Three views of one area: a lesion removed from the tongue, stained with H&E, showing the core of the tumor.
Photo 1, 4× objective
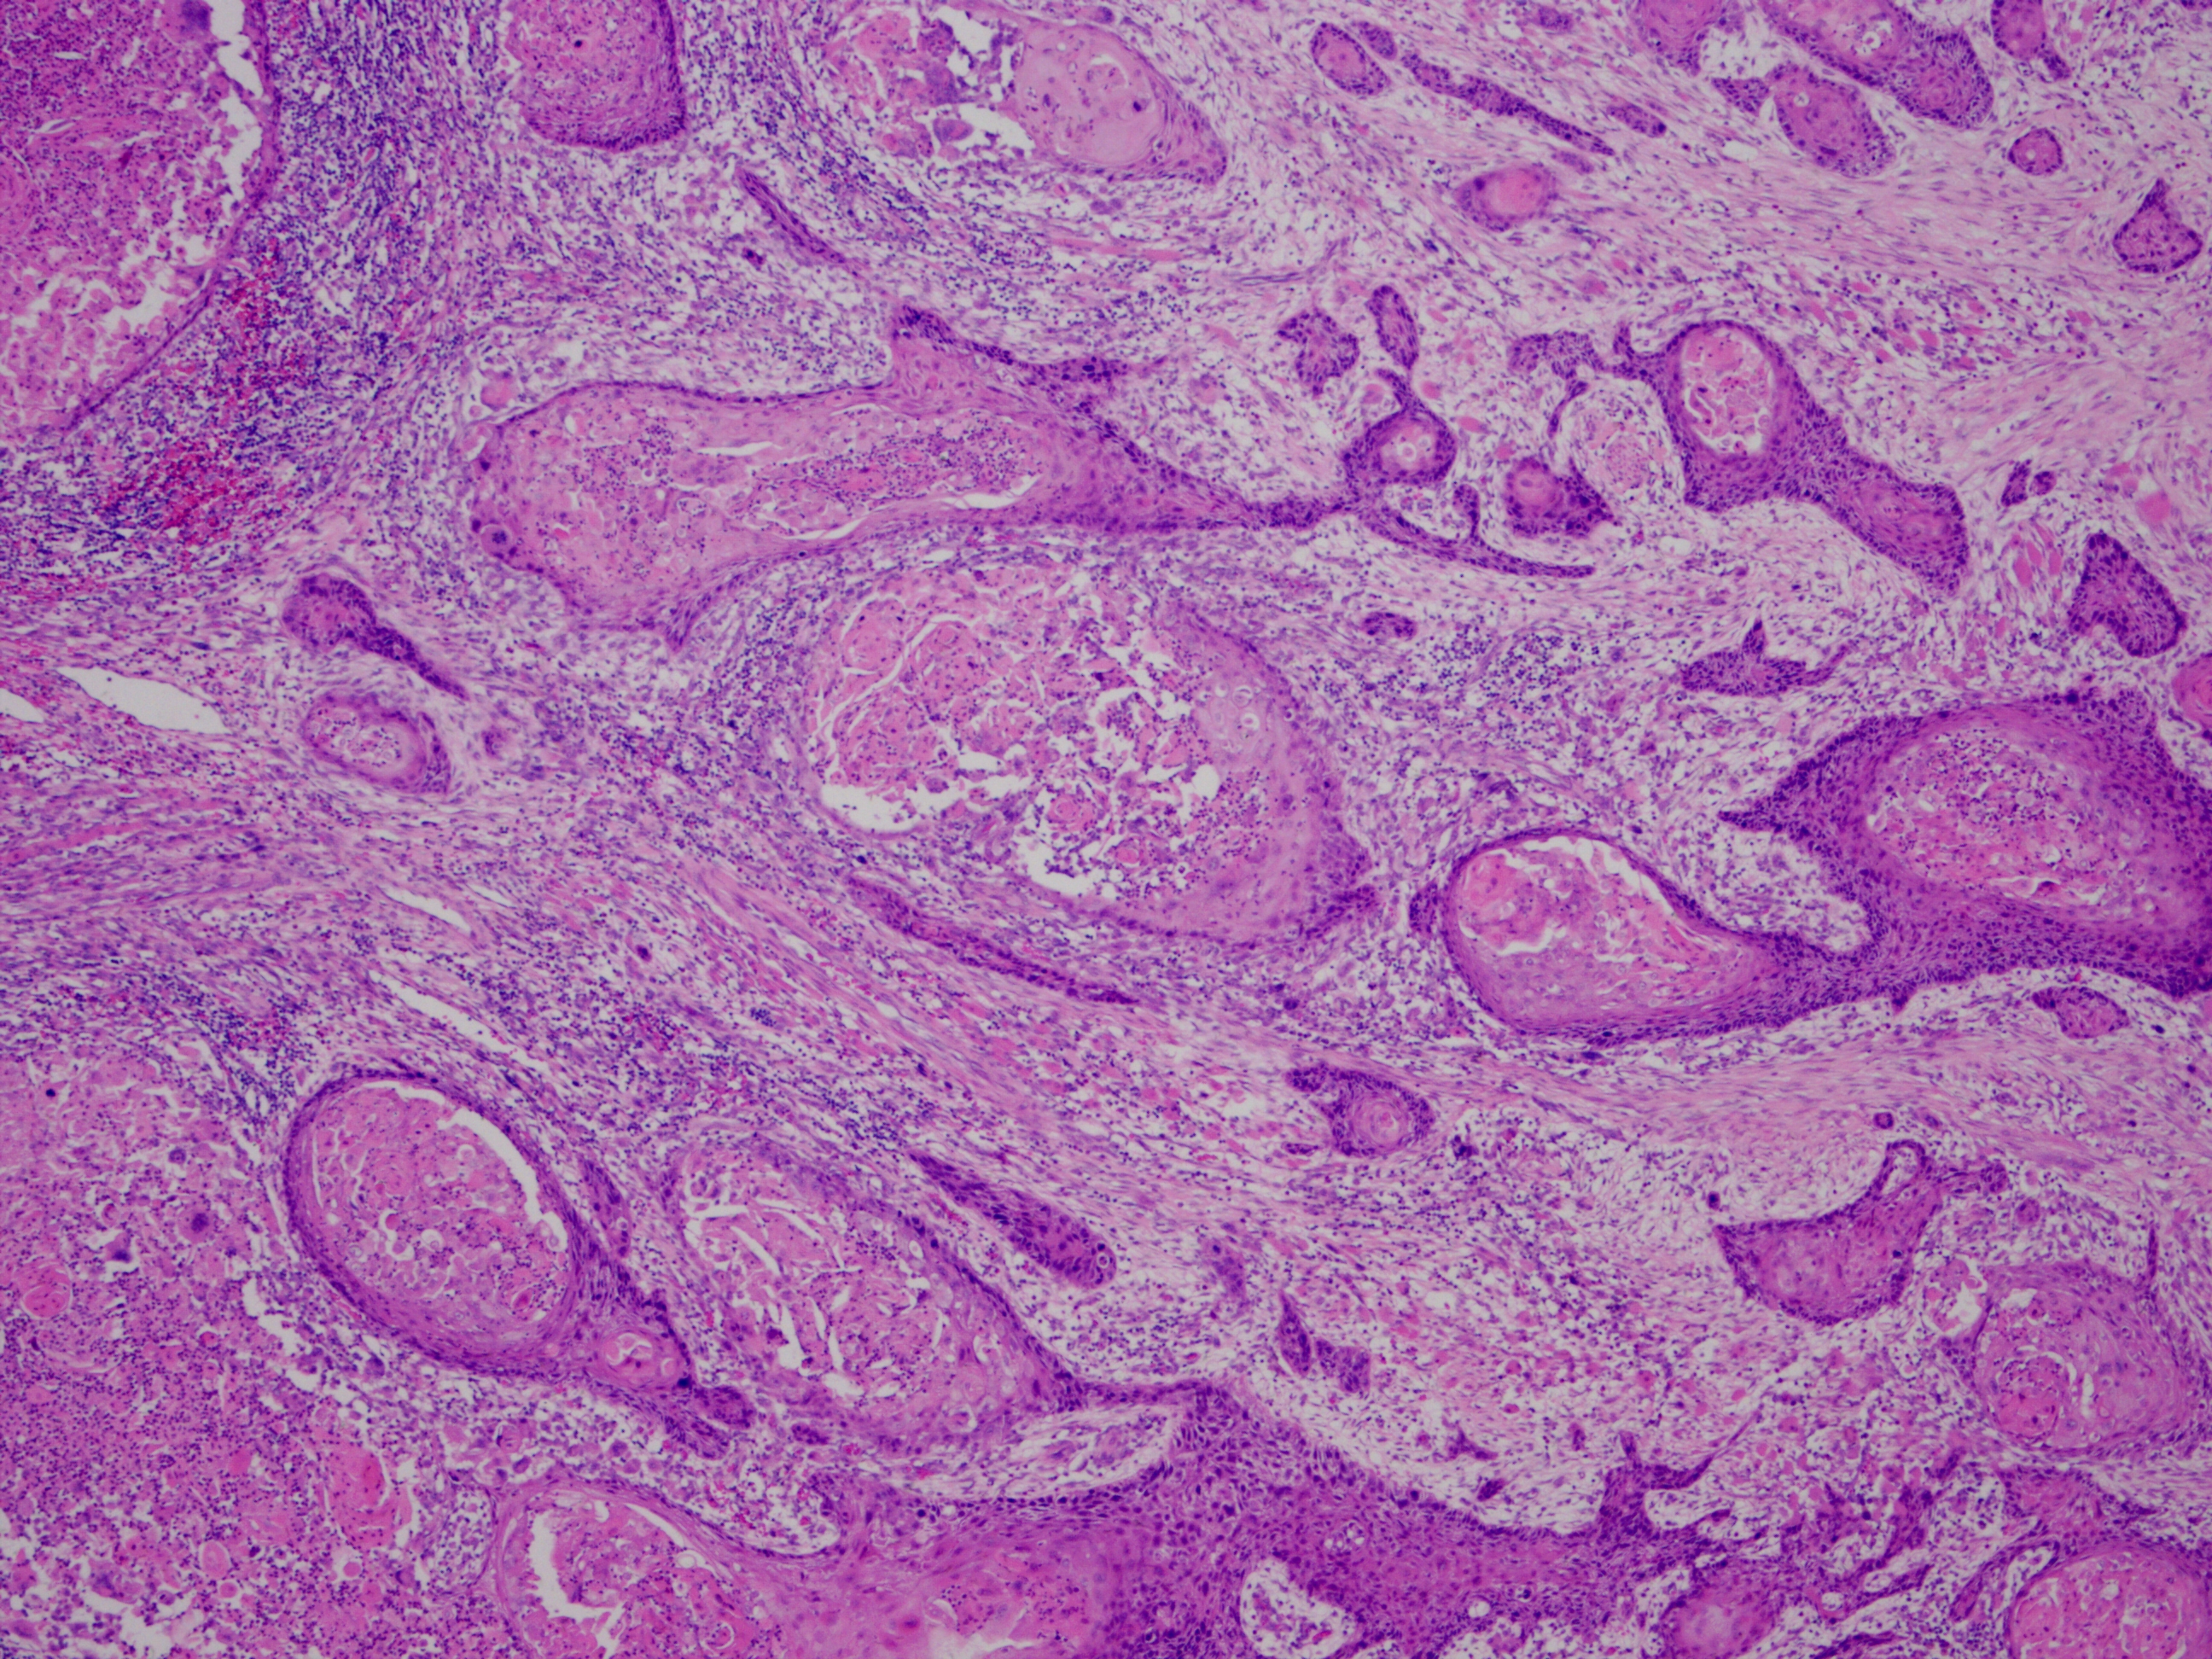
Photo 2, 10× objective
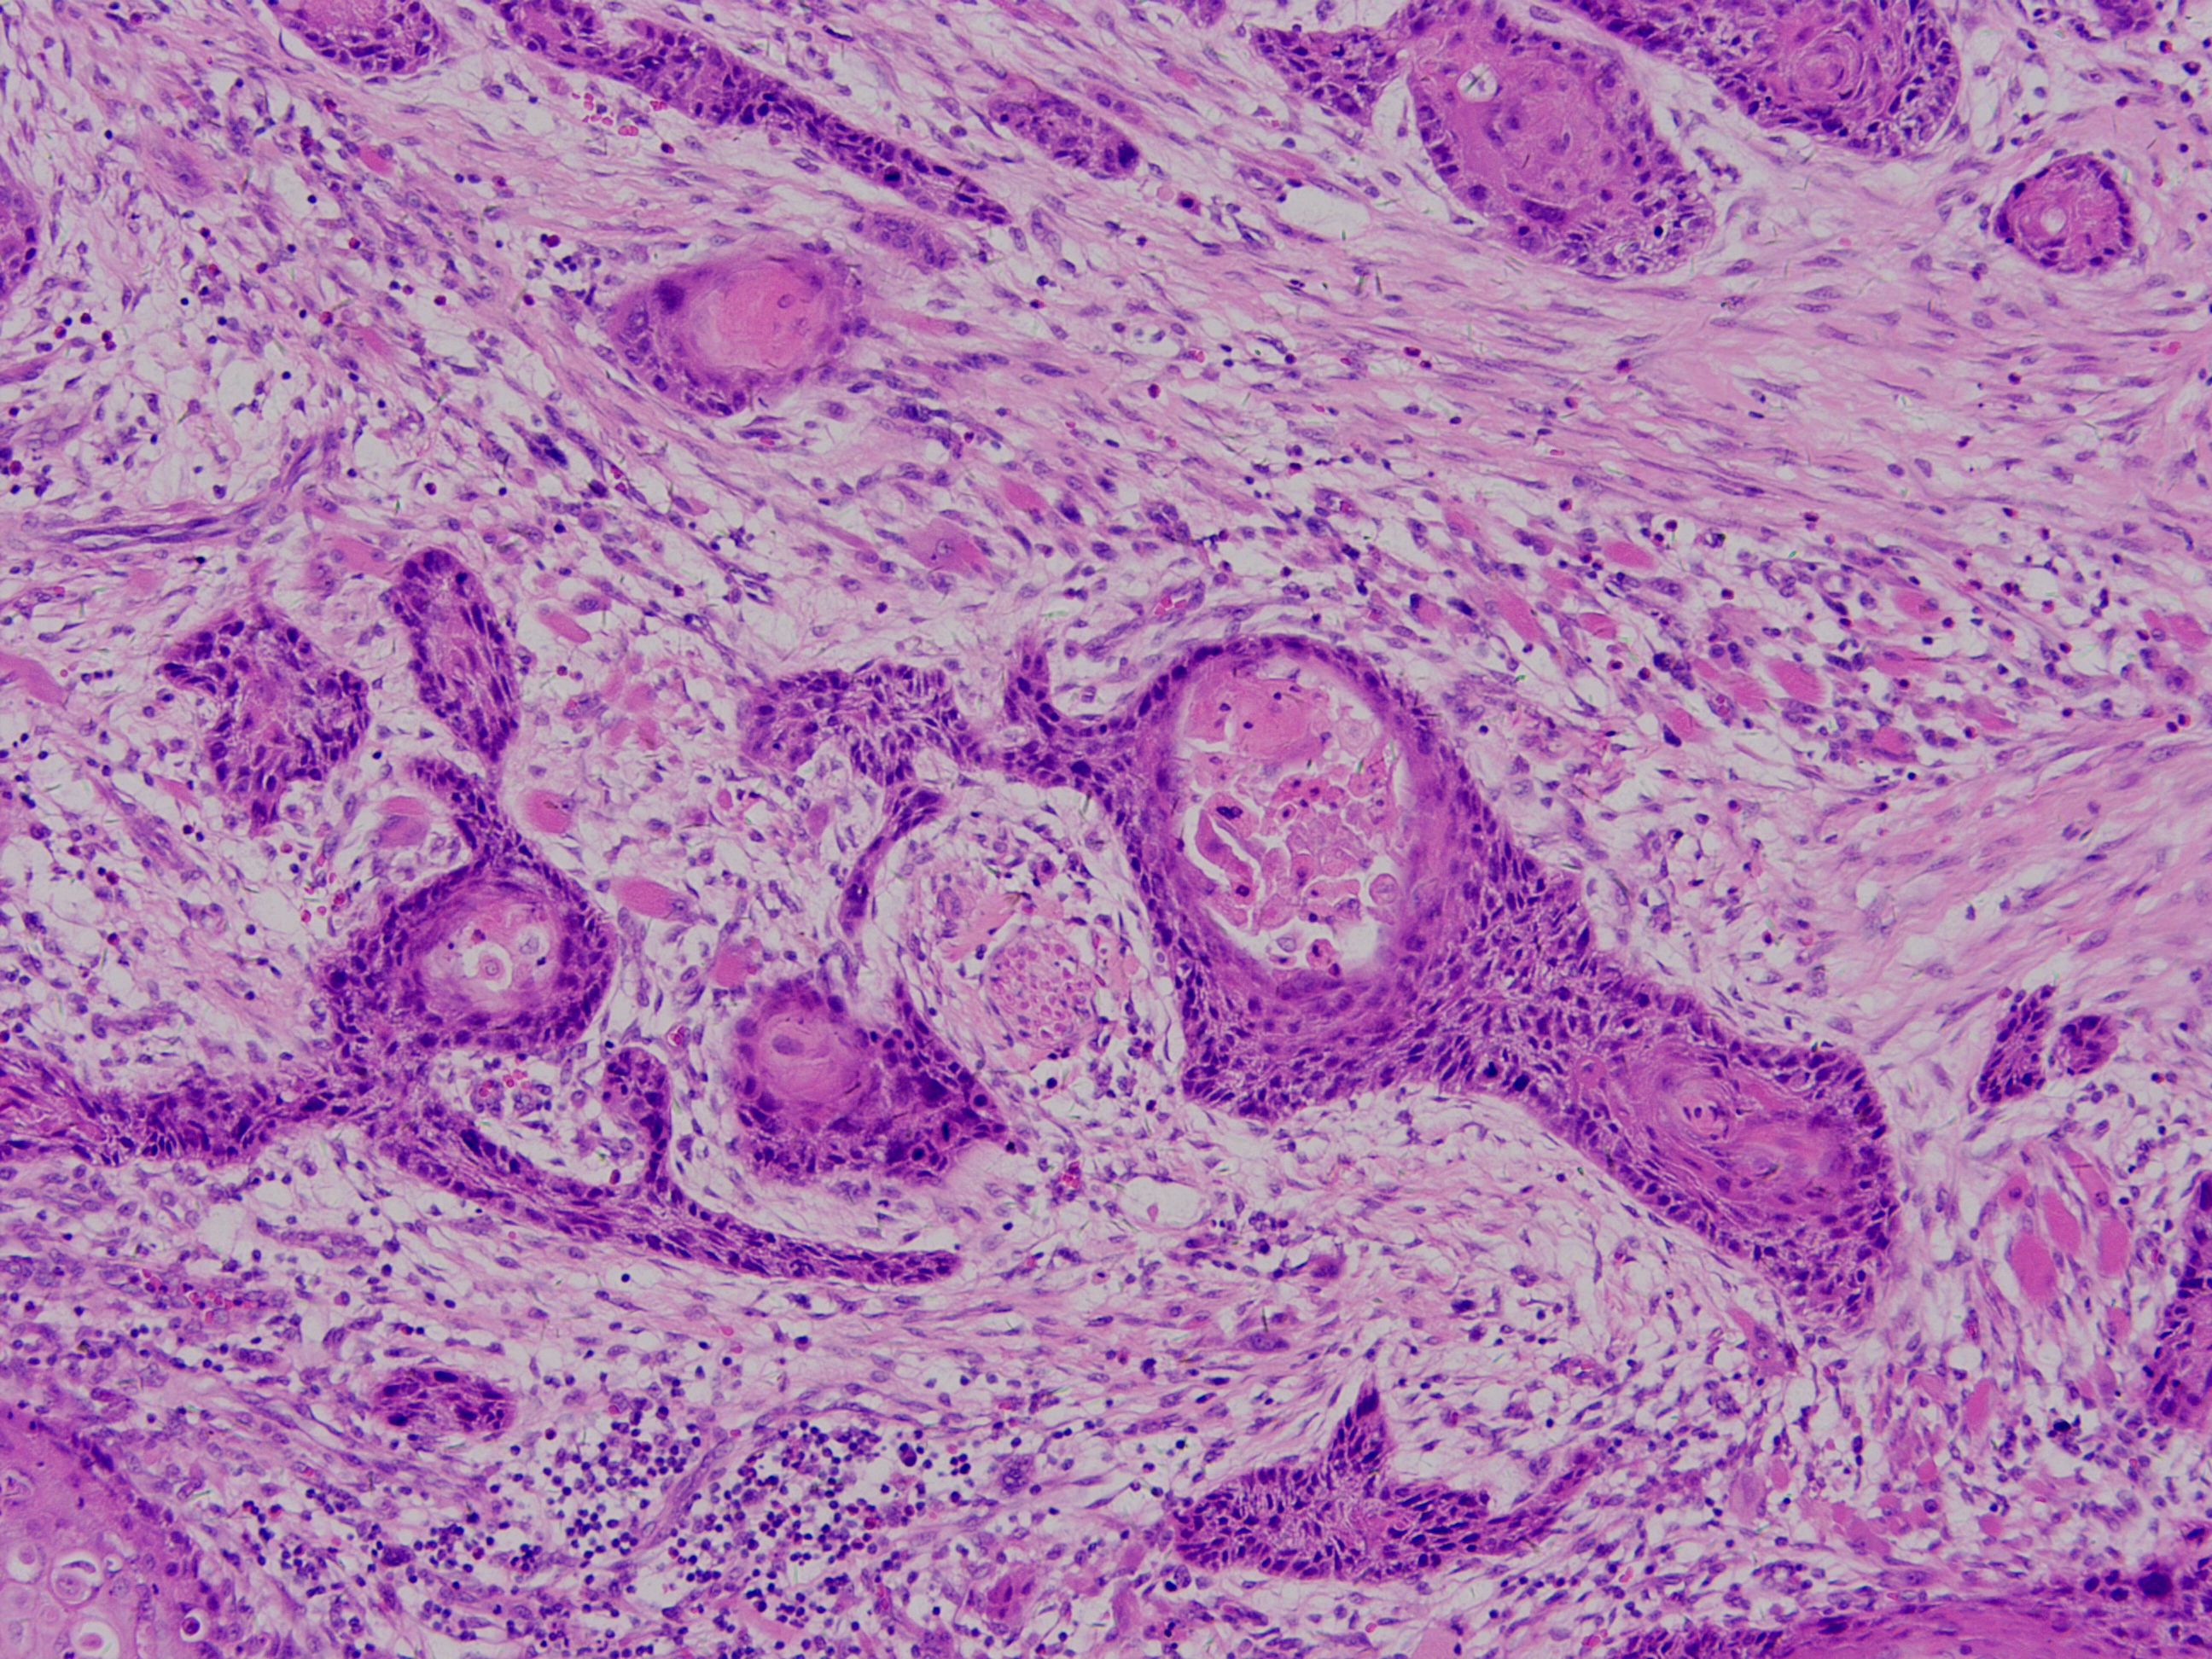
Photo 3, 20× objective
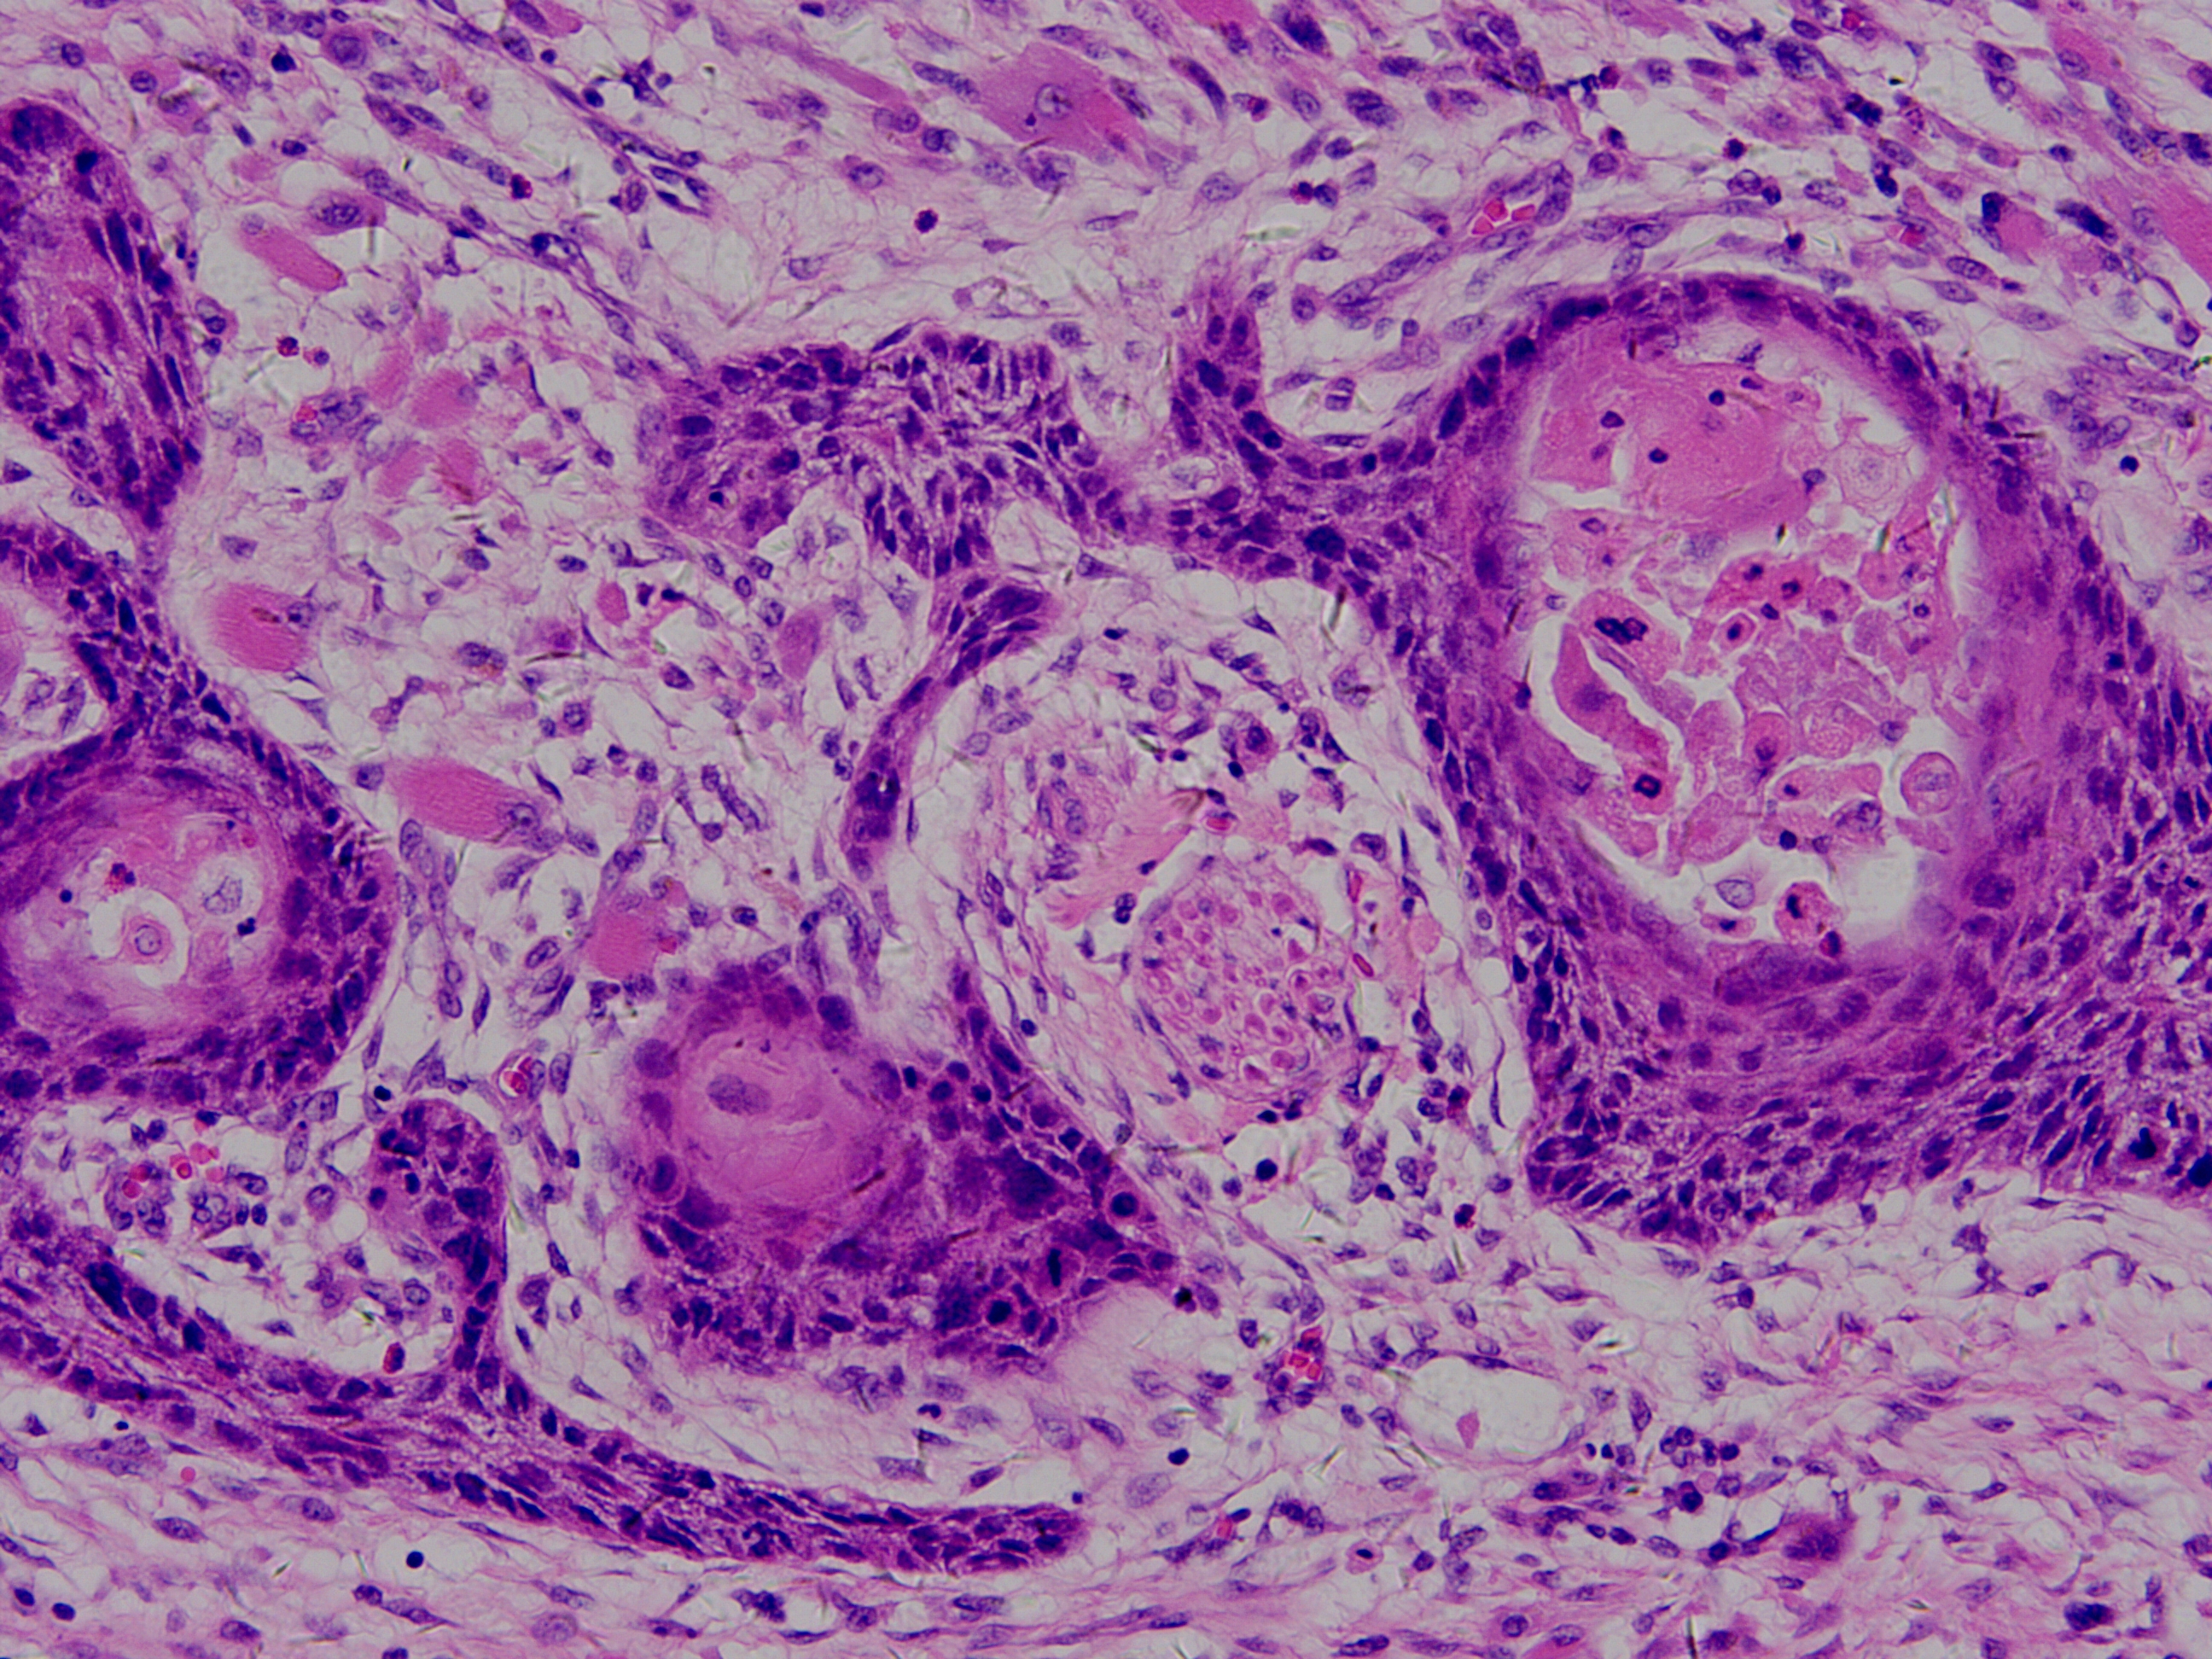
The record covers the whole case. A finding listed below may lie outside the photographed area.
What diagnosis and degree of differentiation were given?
Oral squamous cell carcinoma, well differentiated.
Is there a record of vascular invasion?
No, none was recorded.
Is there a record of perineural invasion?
No.
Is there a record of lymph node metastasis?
No, none was recorded.
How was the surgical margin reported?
Clear of tumor.